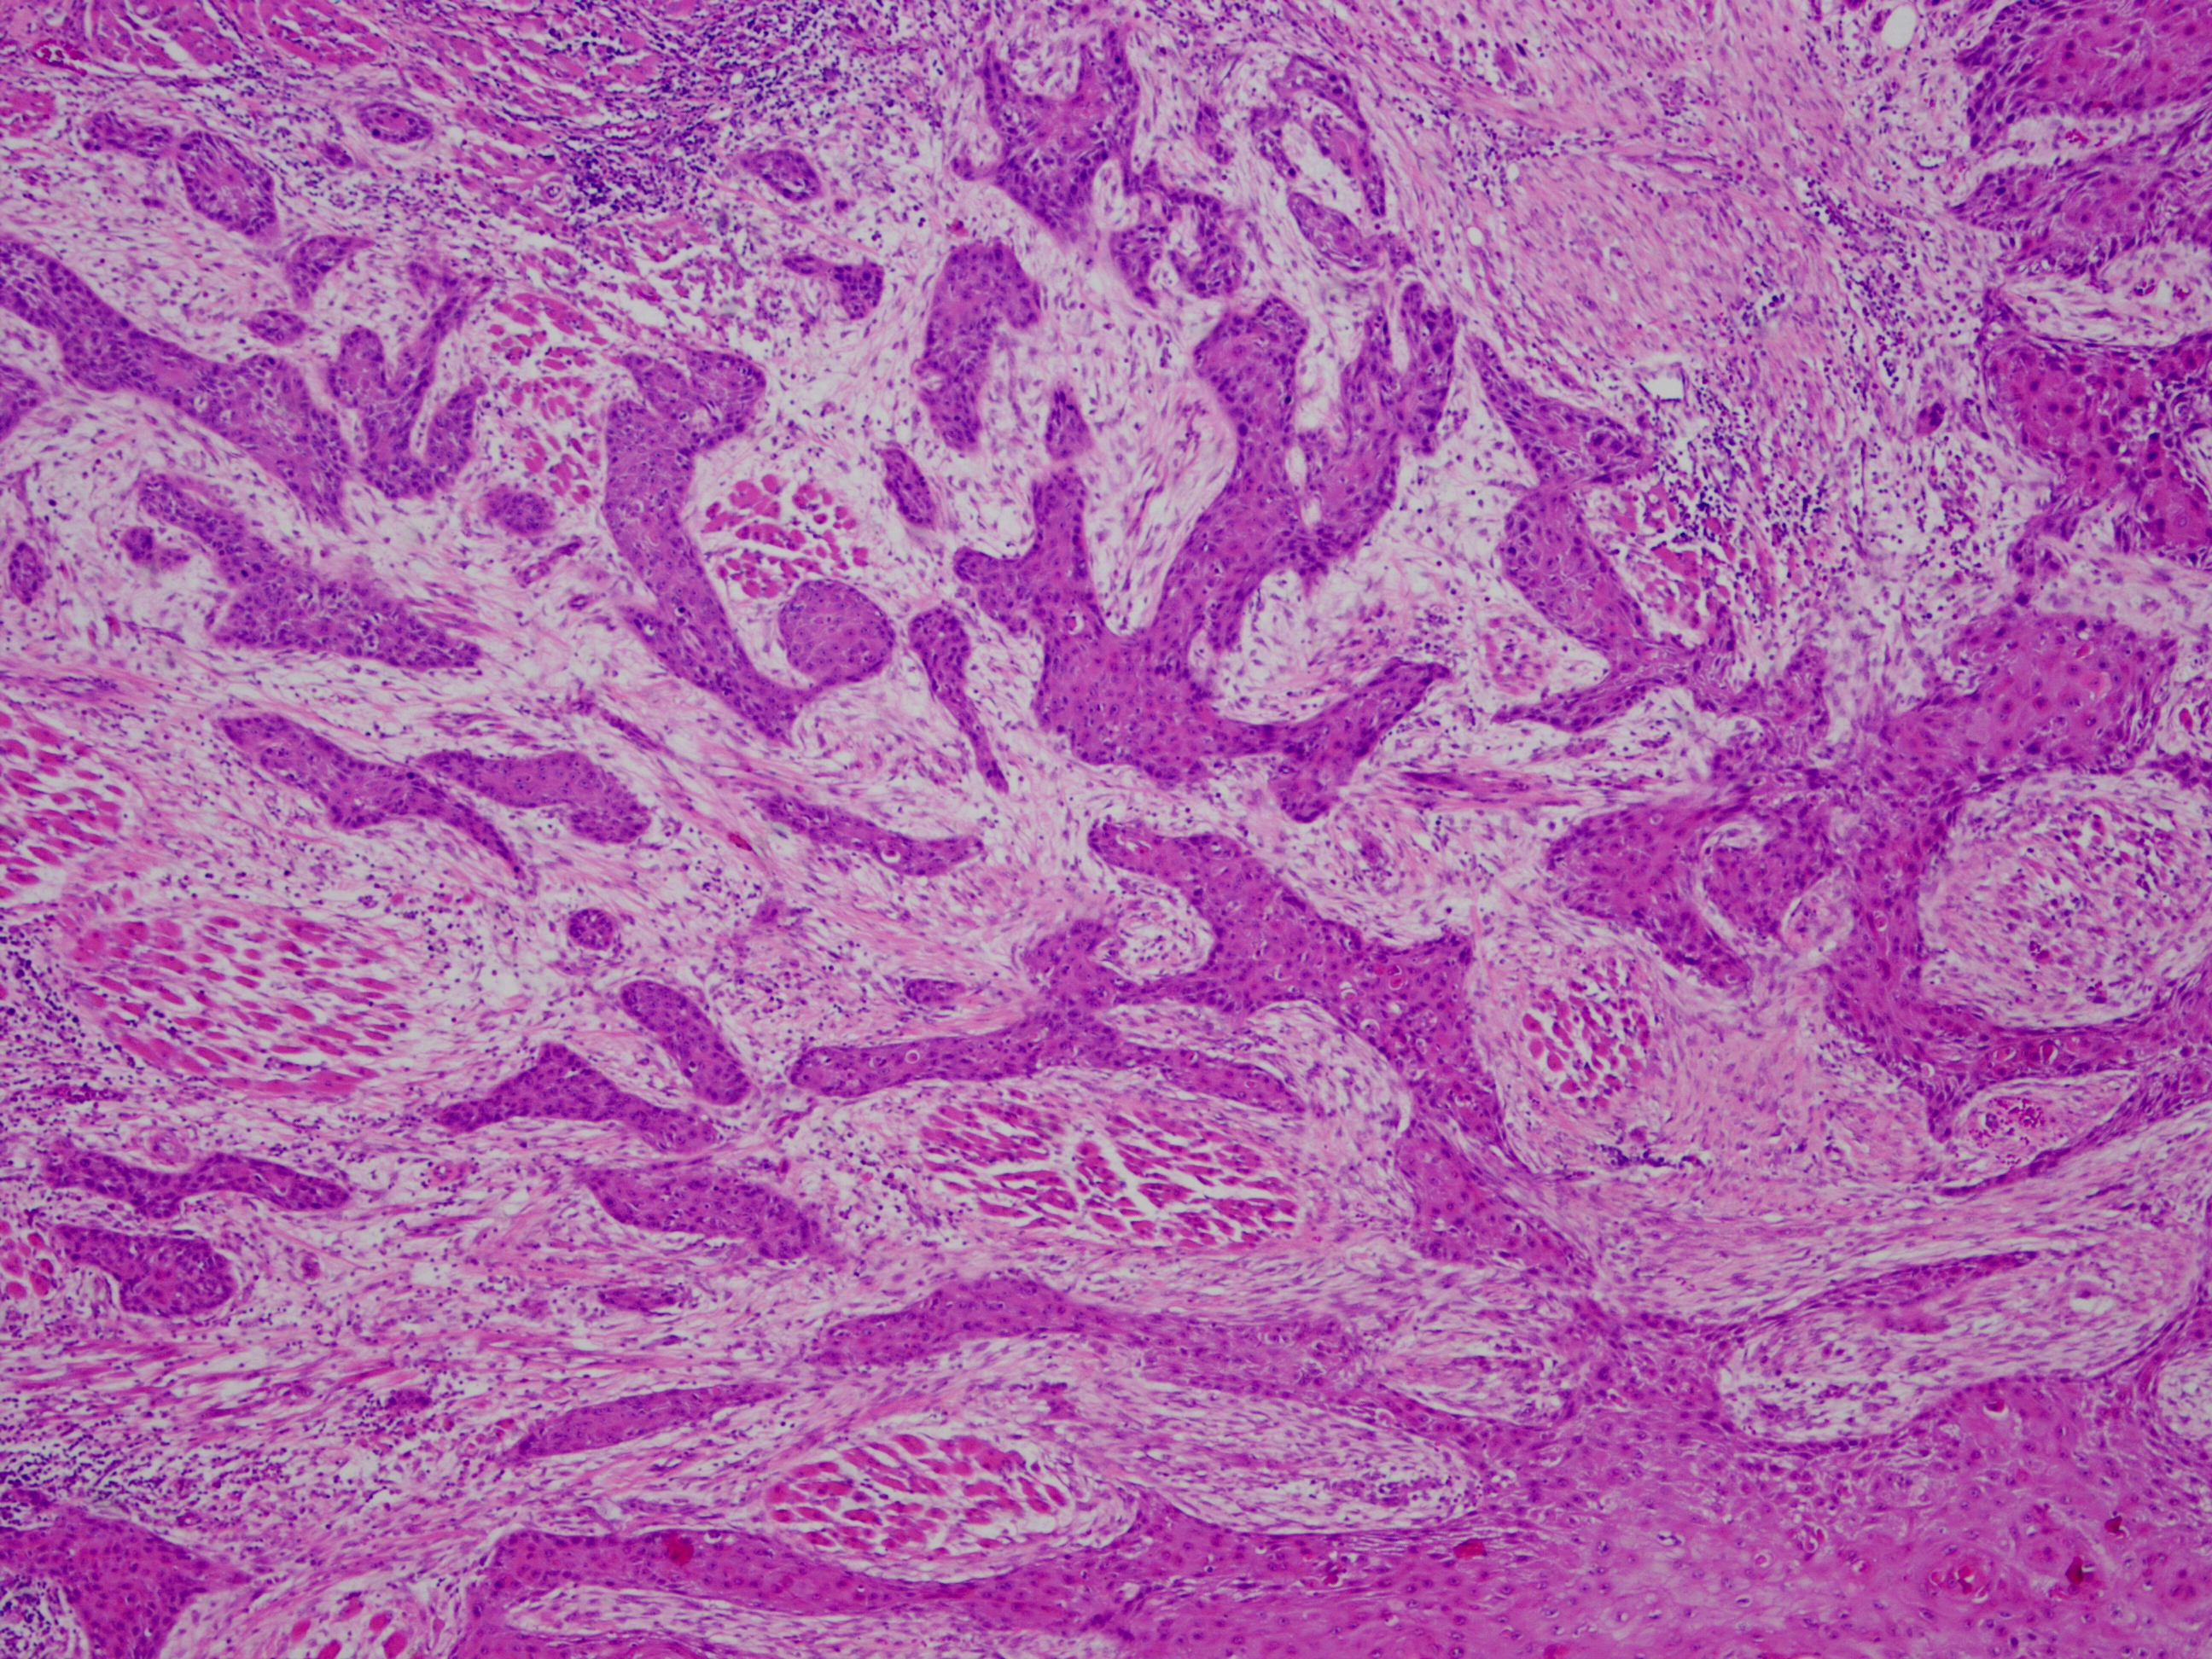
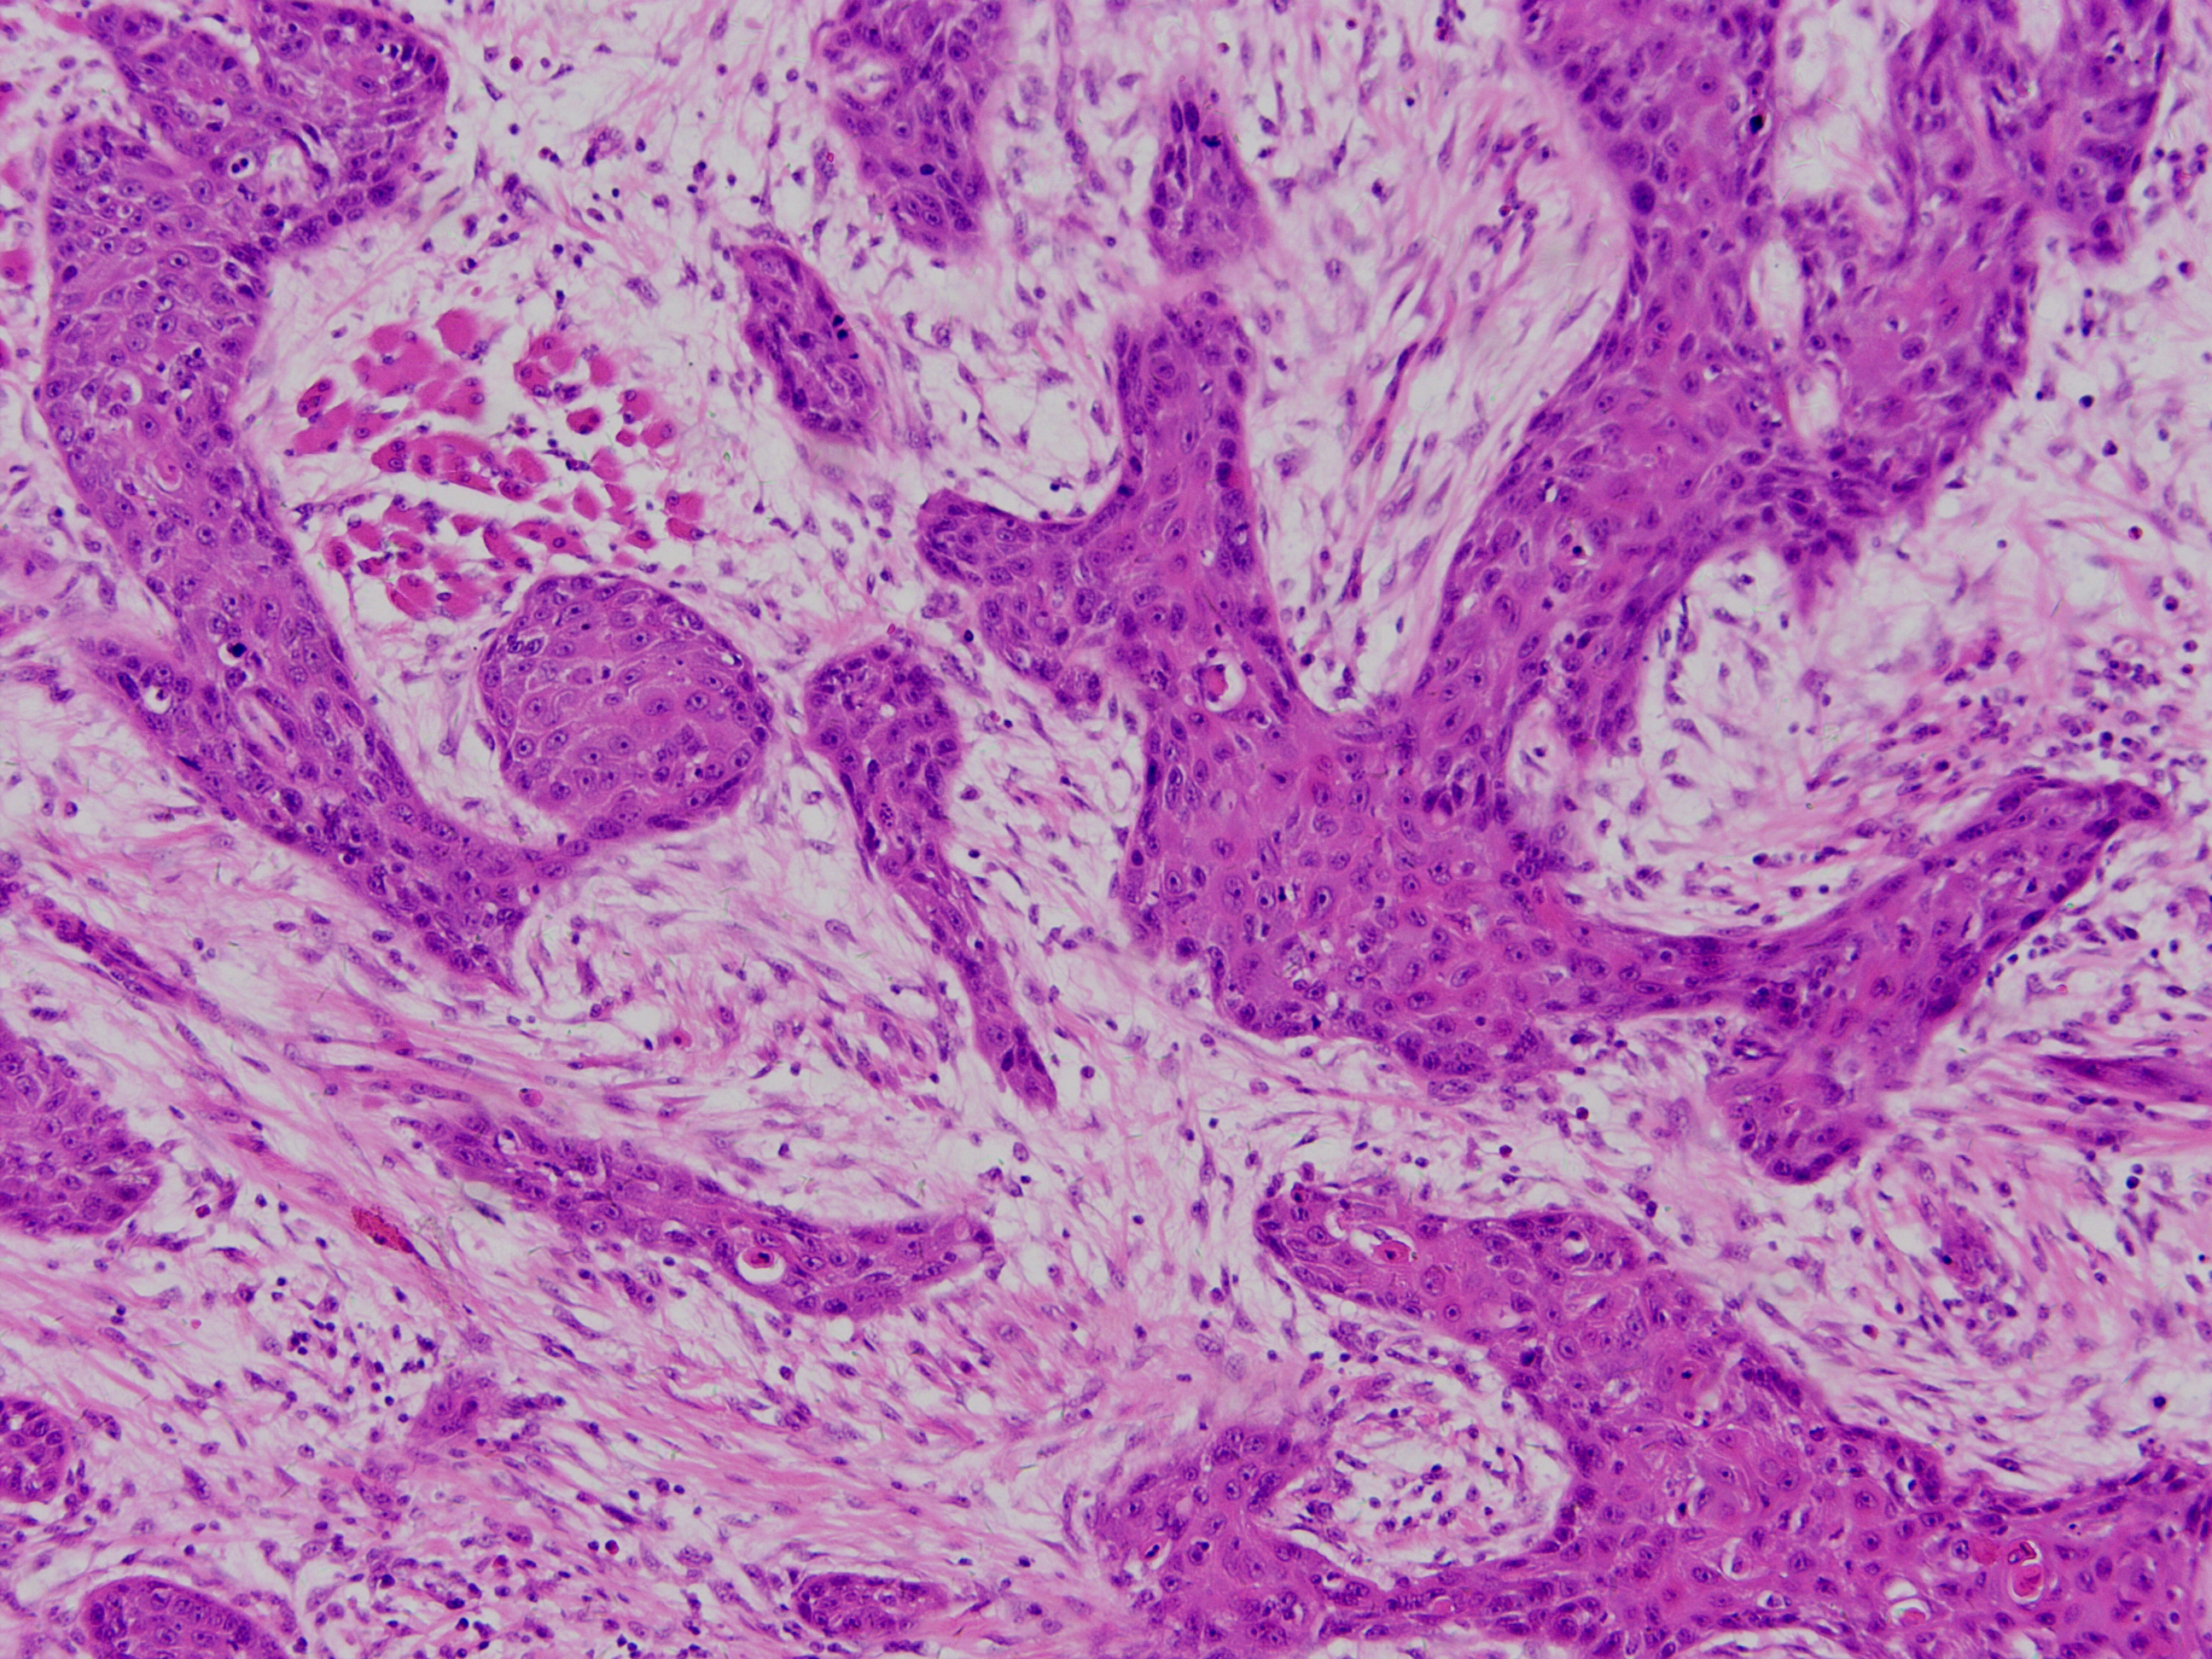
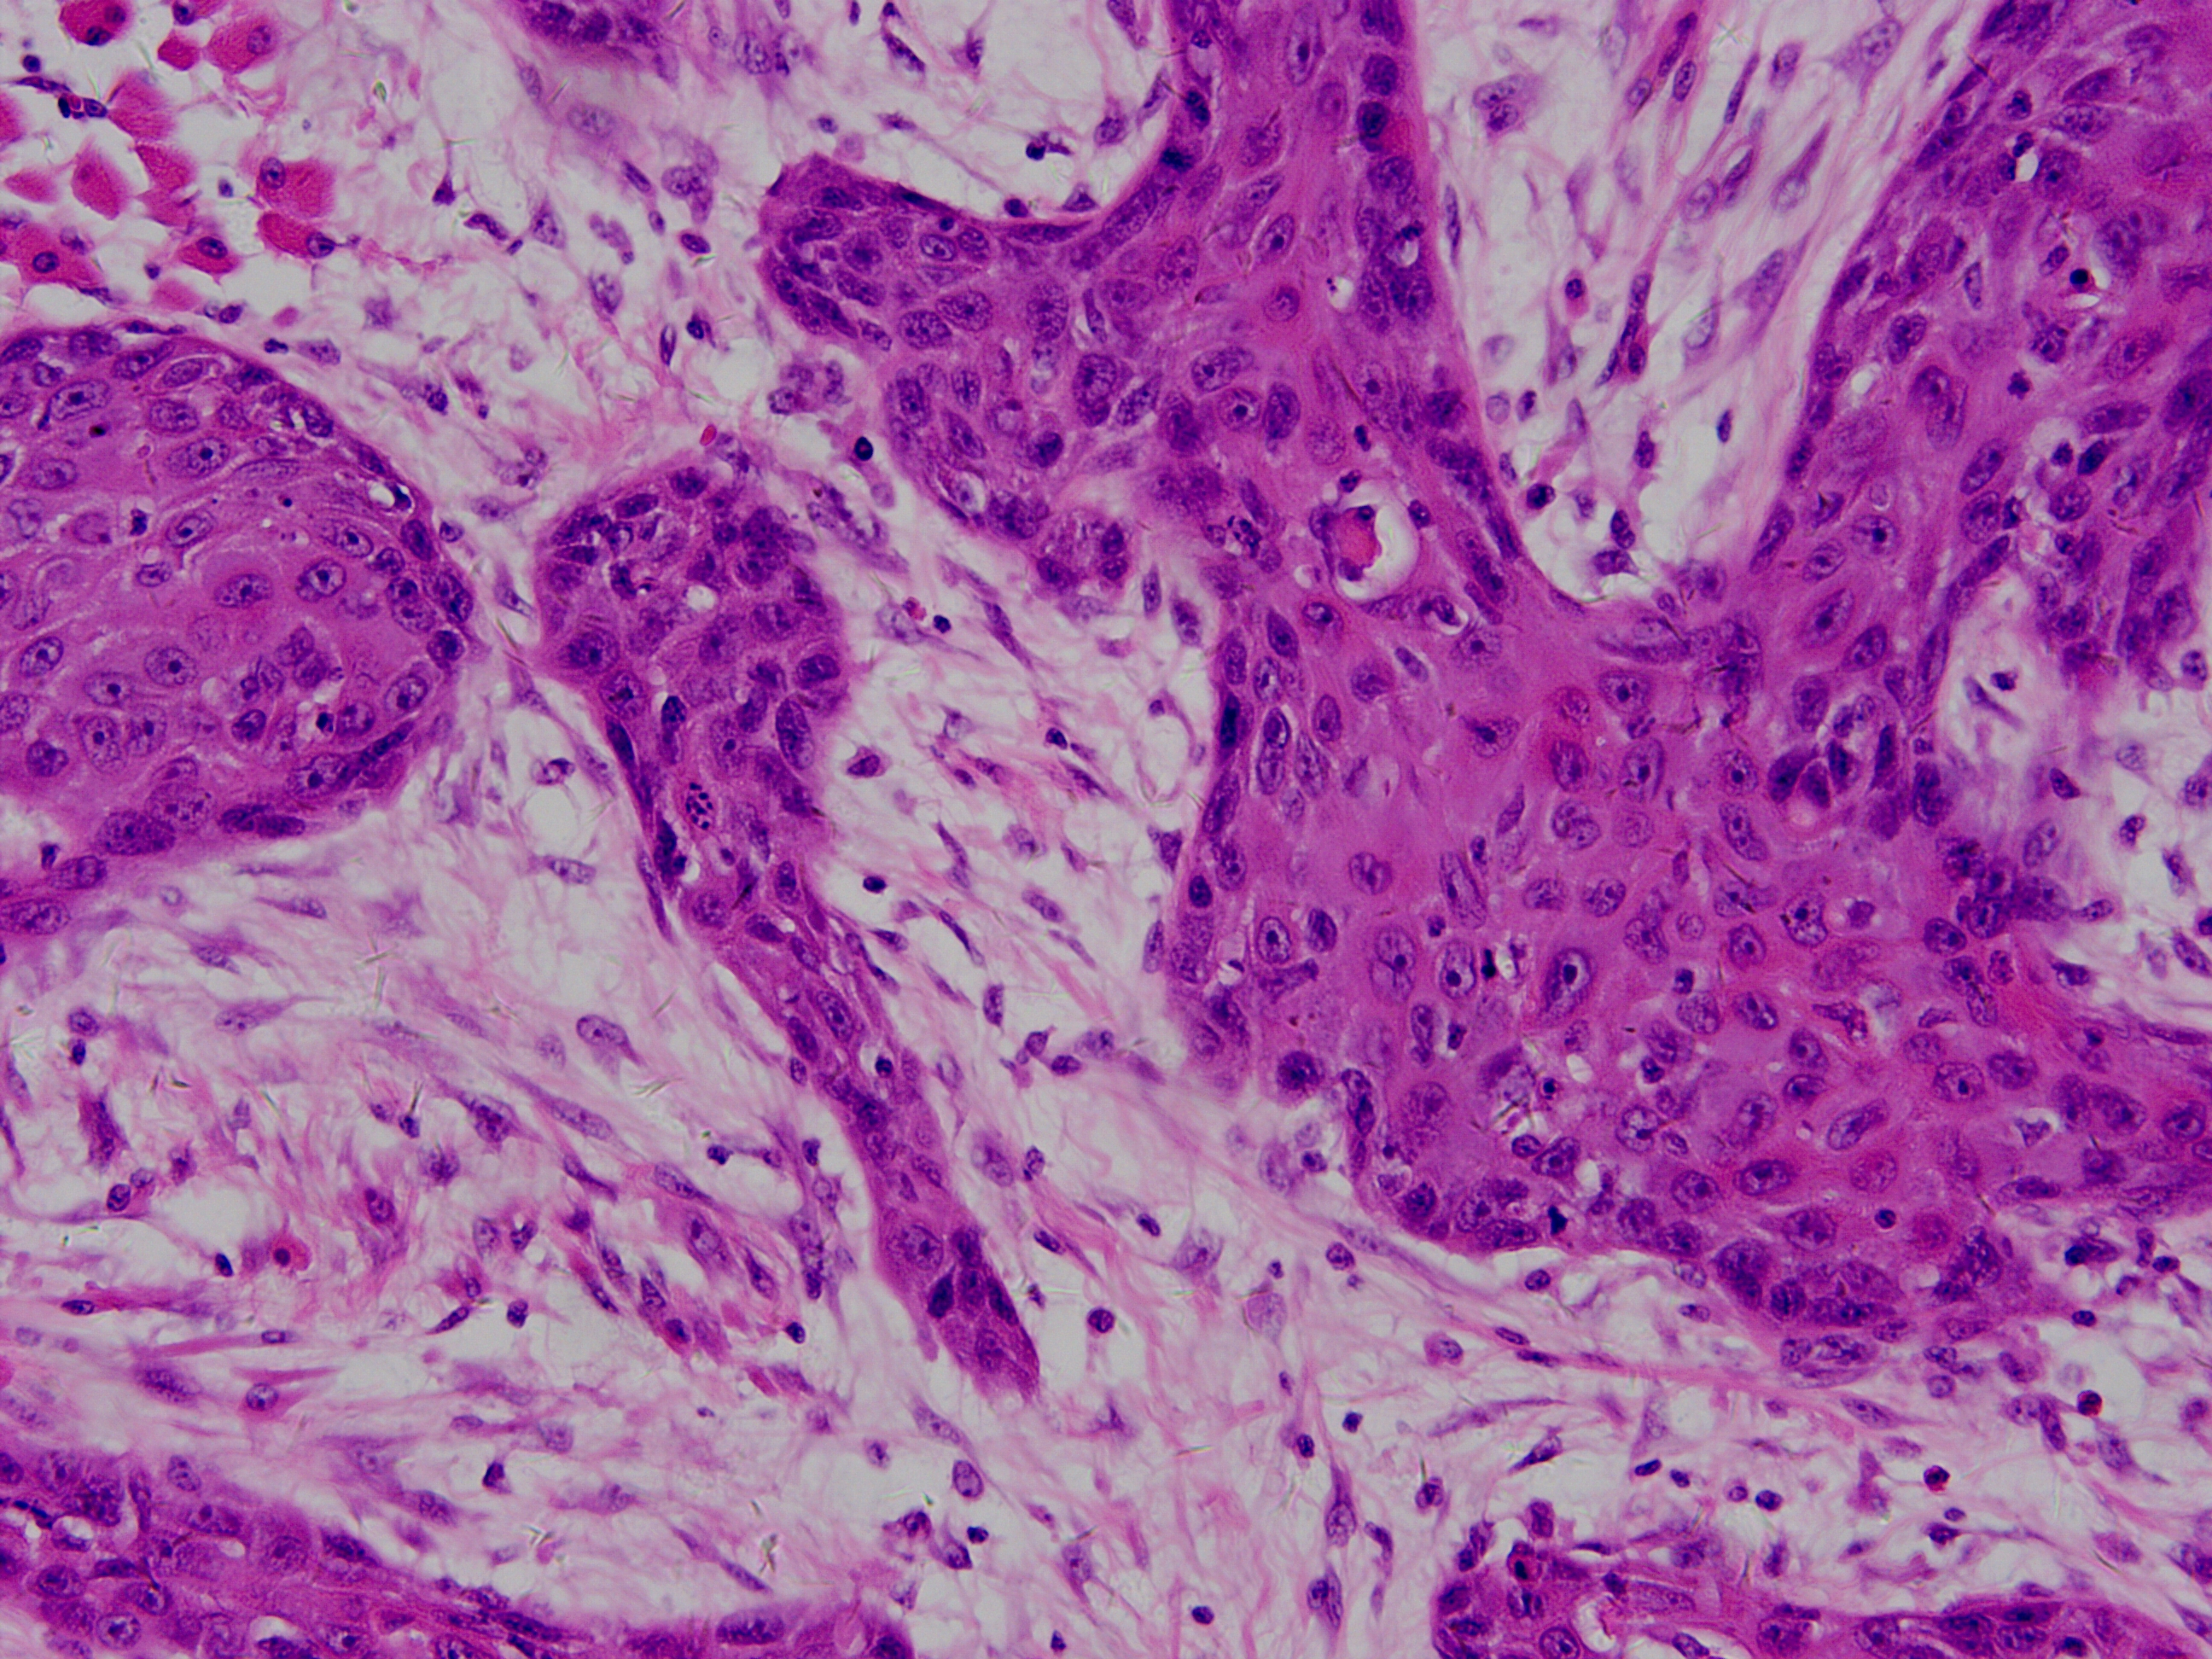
Formalin-fixed, paraffin-embedded tissue from the tongue, stained with H&E; three views of one area from the core of the tumor at original magnifications of x40, x100 and x200, in that order.
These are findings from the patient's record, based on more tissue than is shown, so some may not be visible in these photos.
The patient's tumor was reported as moderately differentiated oral squamous cell carcinoma. The record also documents perineural invasion. The record does not list vascular invasion or regional lymph node metastasis. The surgical margin was negative.